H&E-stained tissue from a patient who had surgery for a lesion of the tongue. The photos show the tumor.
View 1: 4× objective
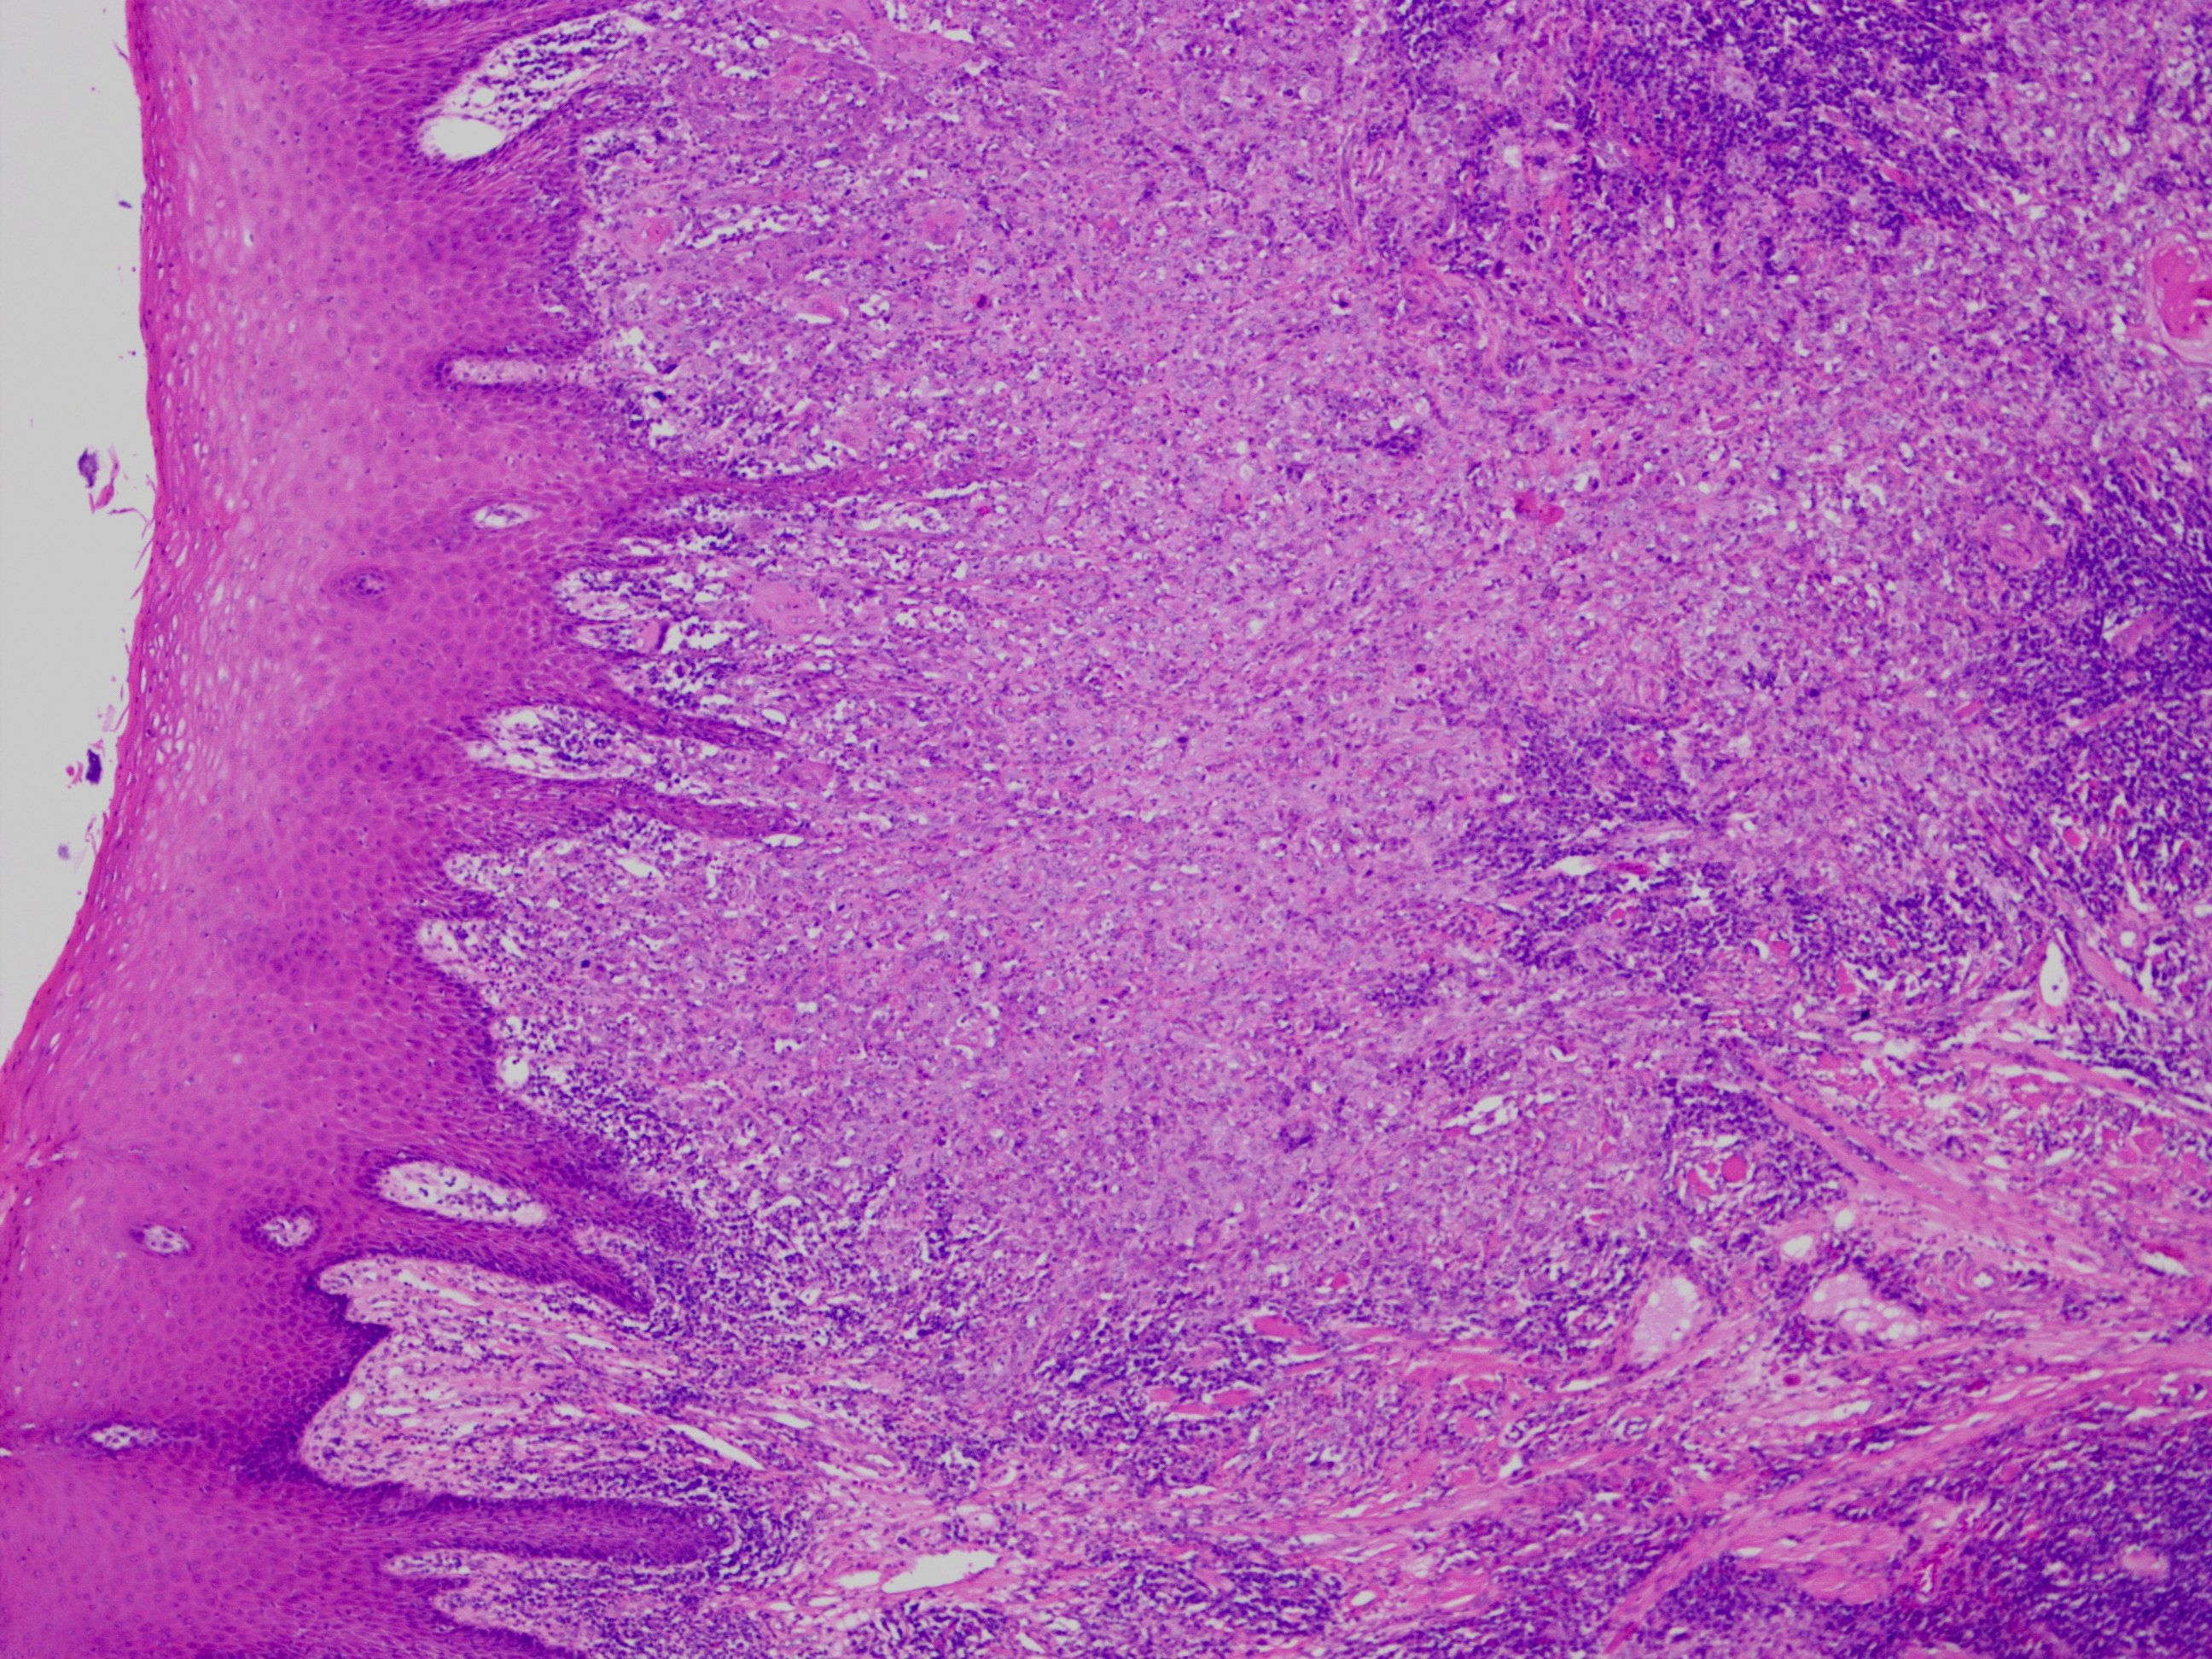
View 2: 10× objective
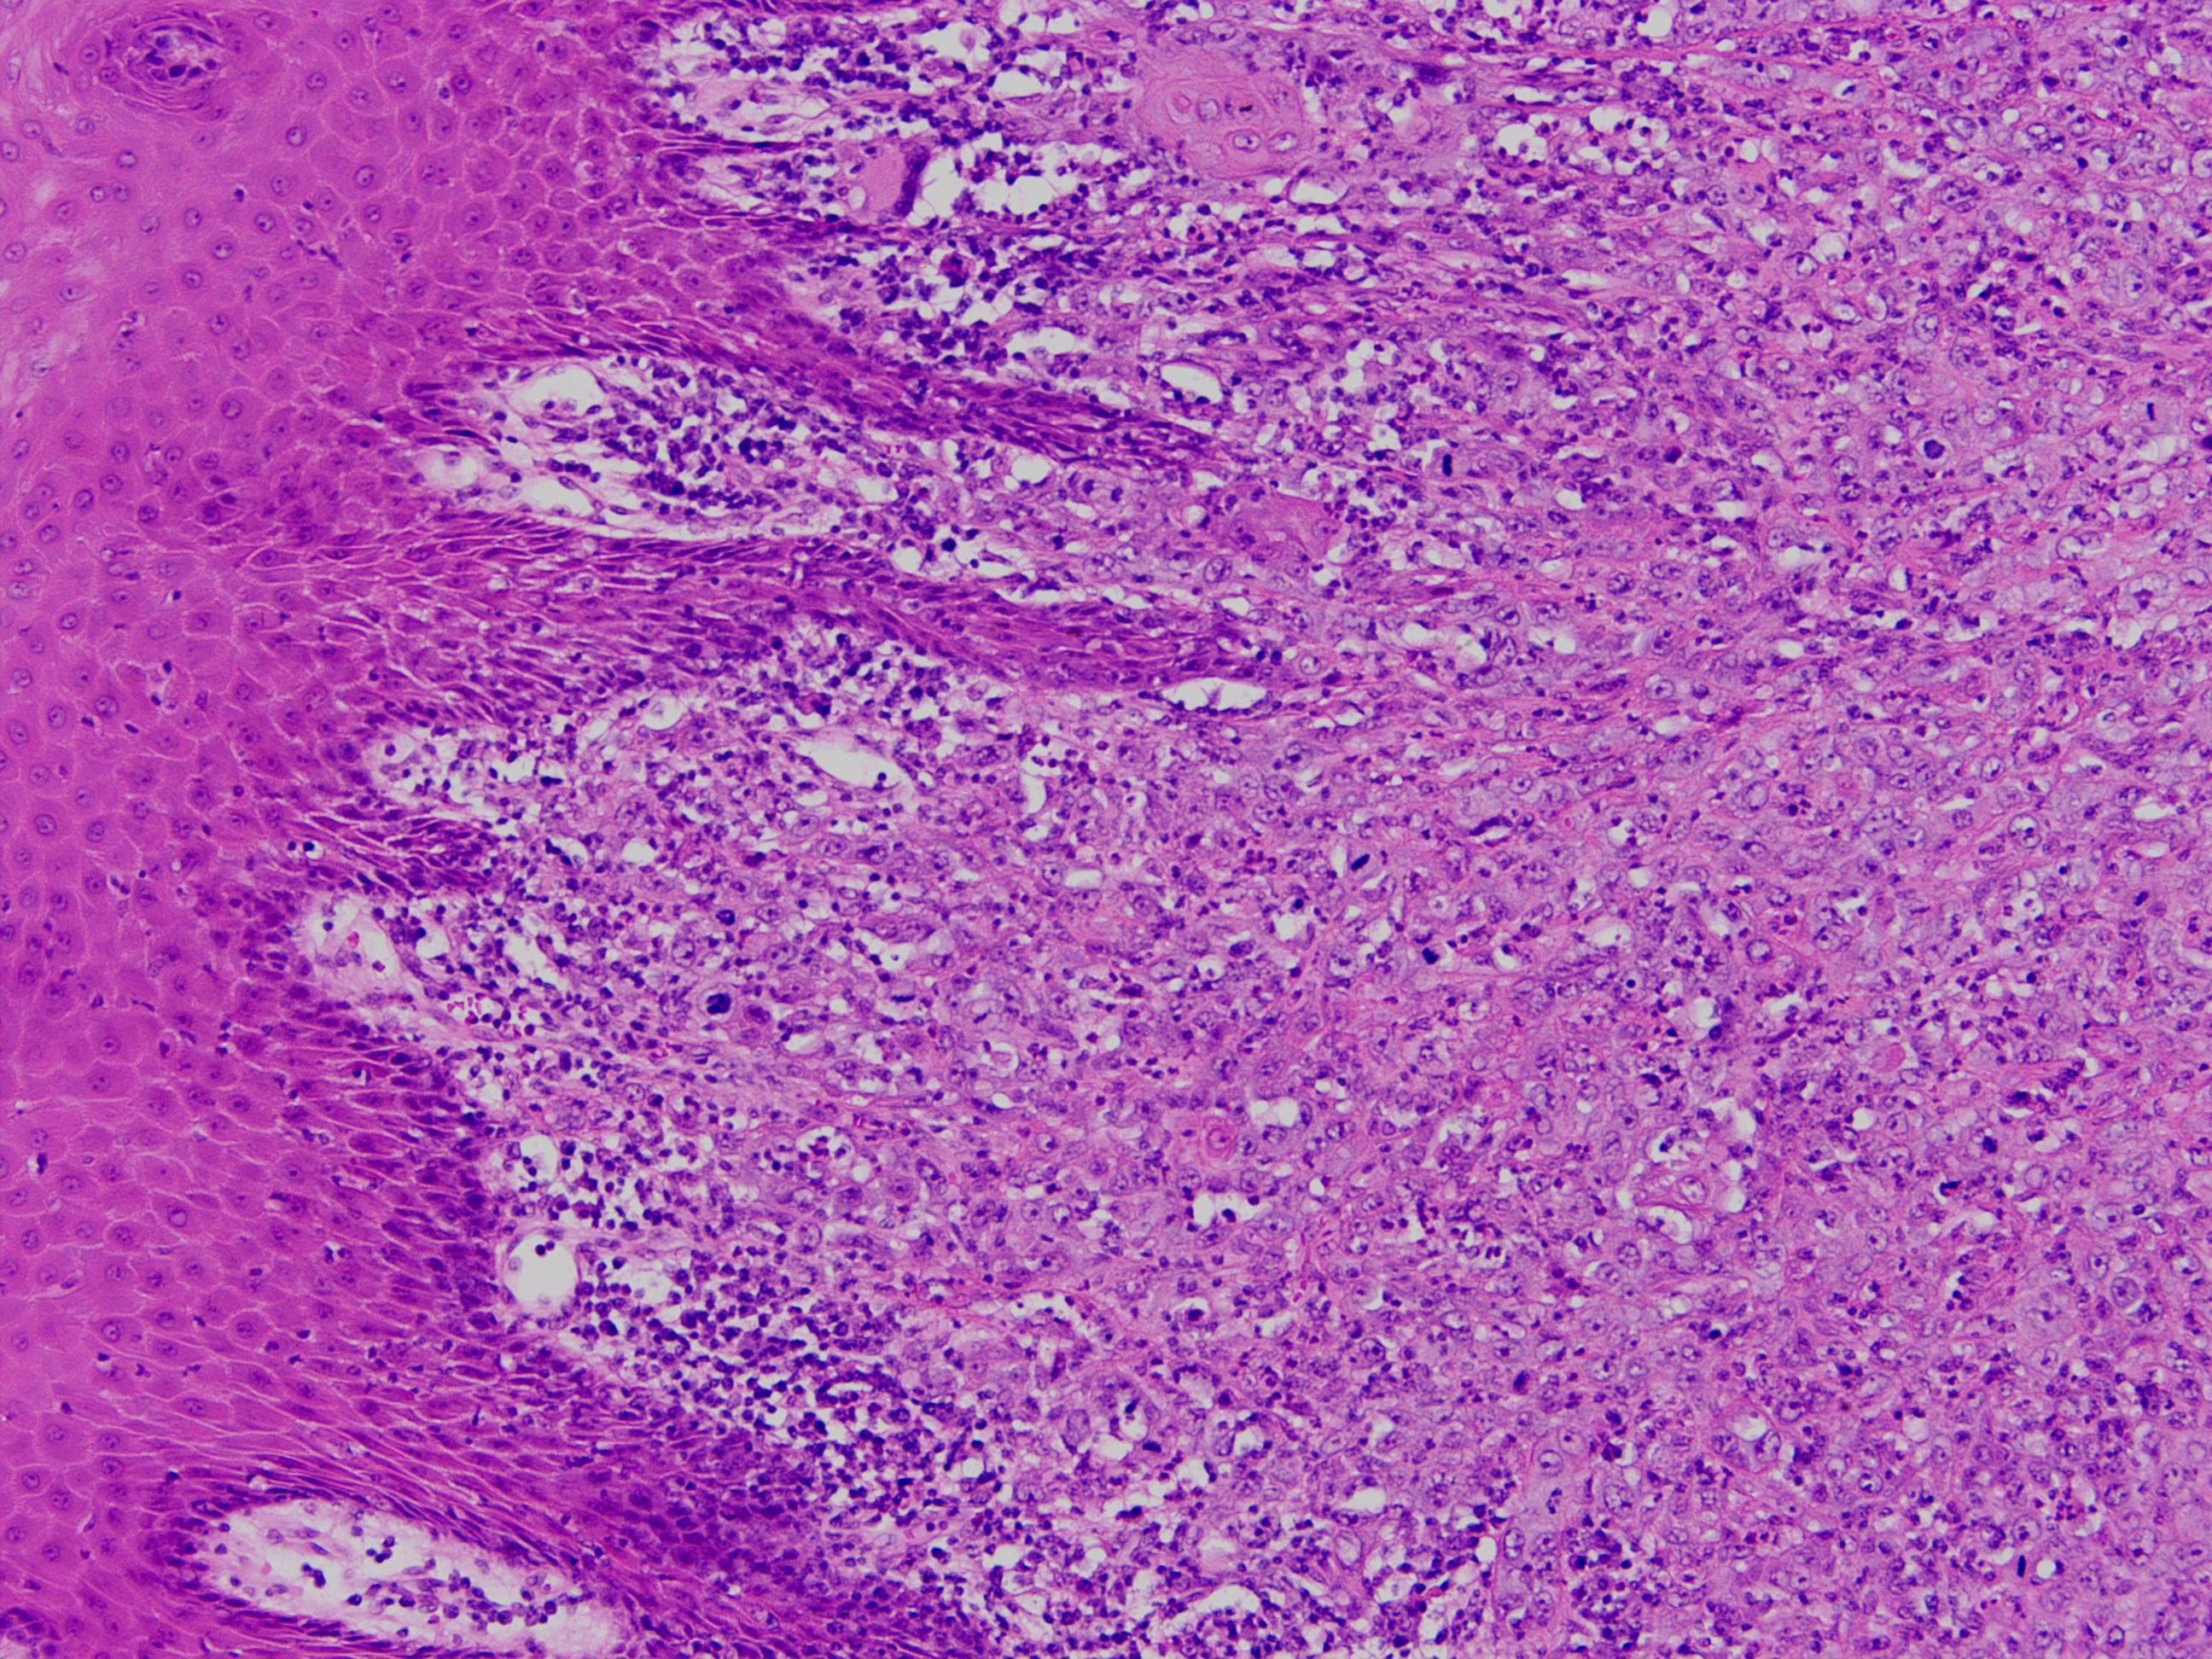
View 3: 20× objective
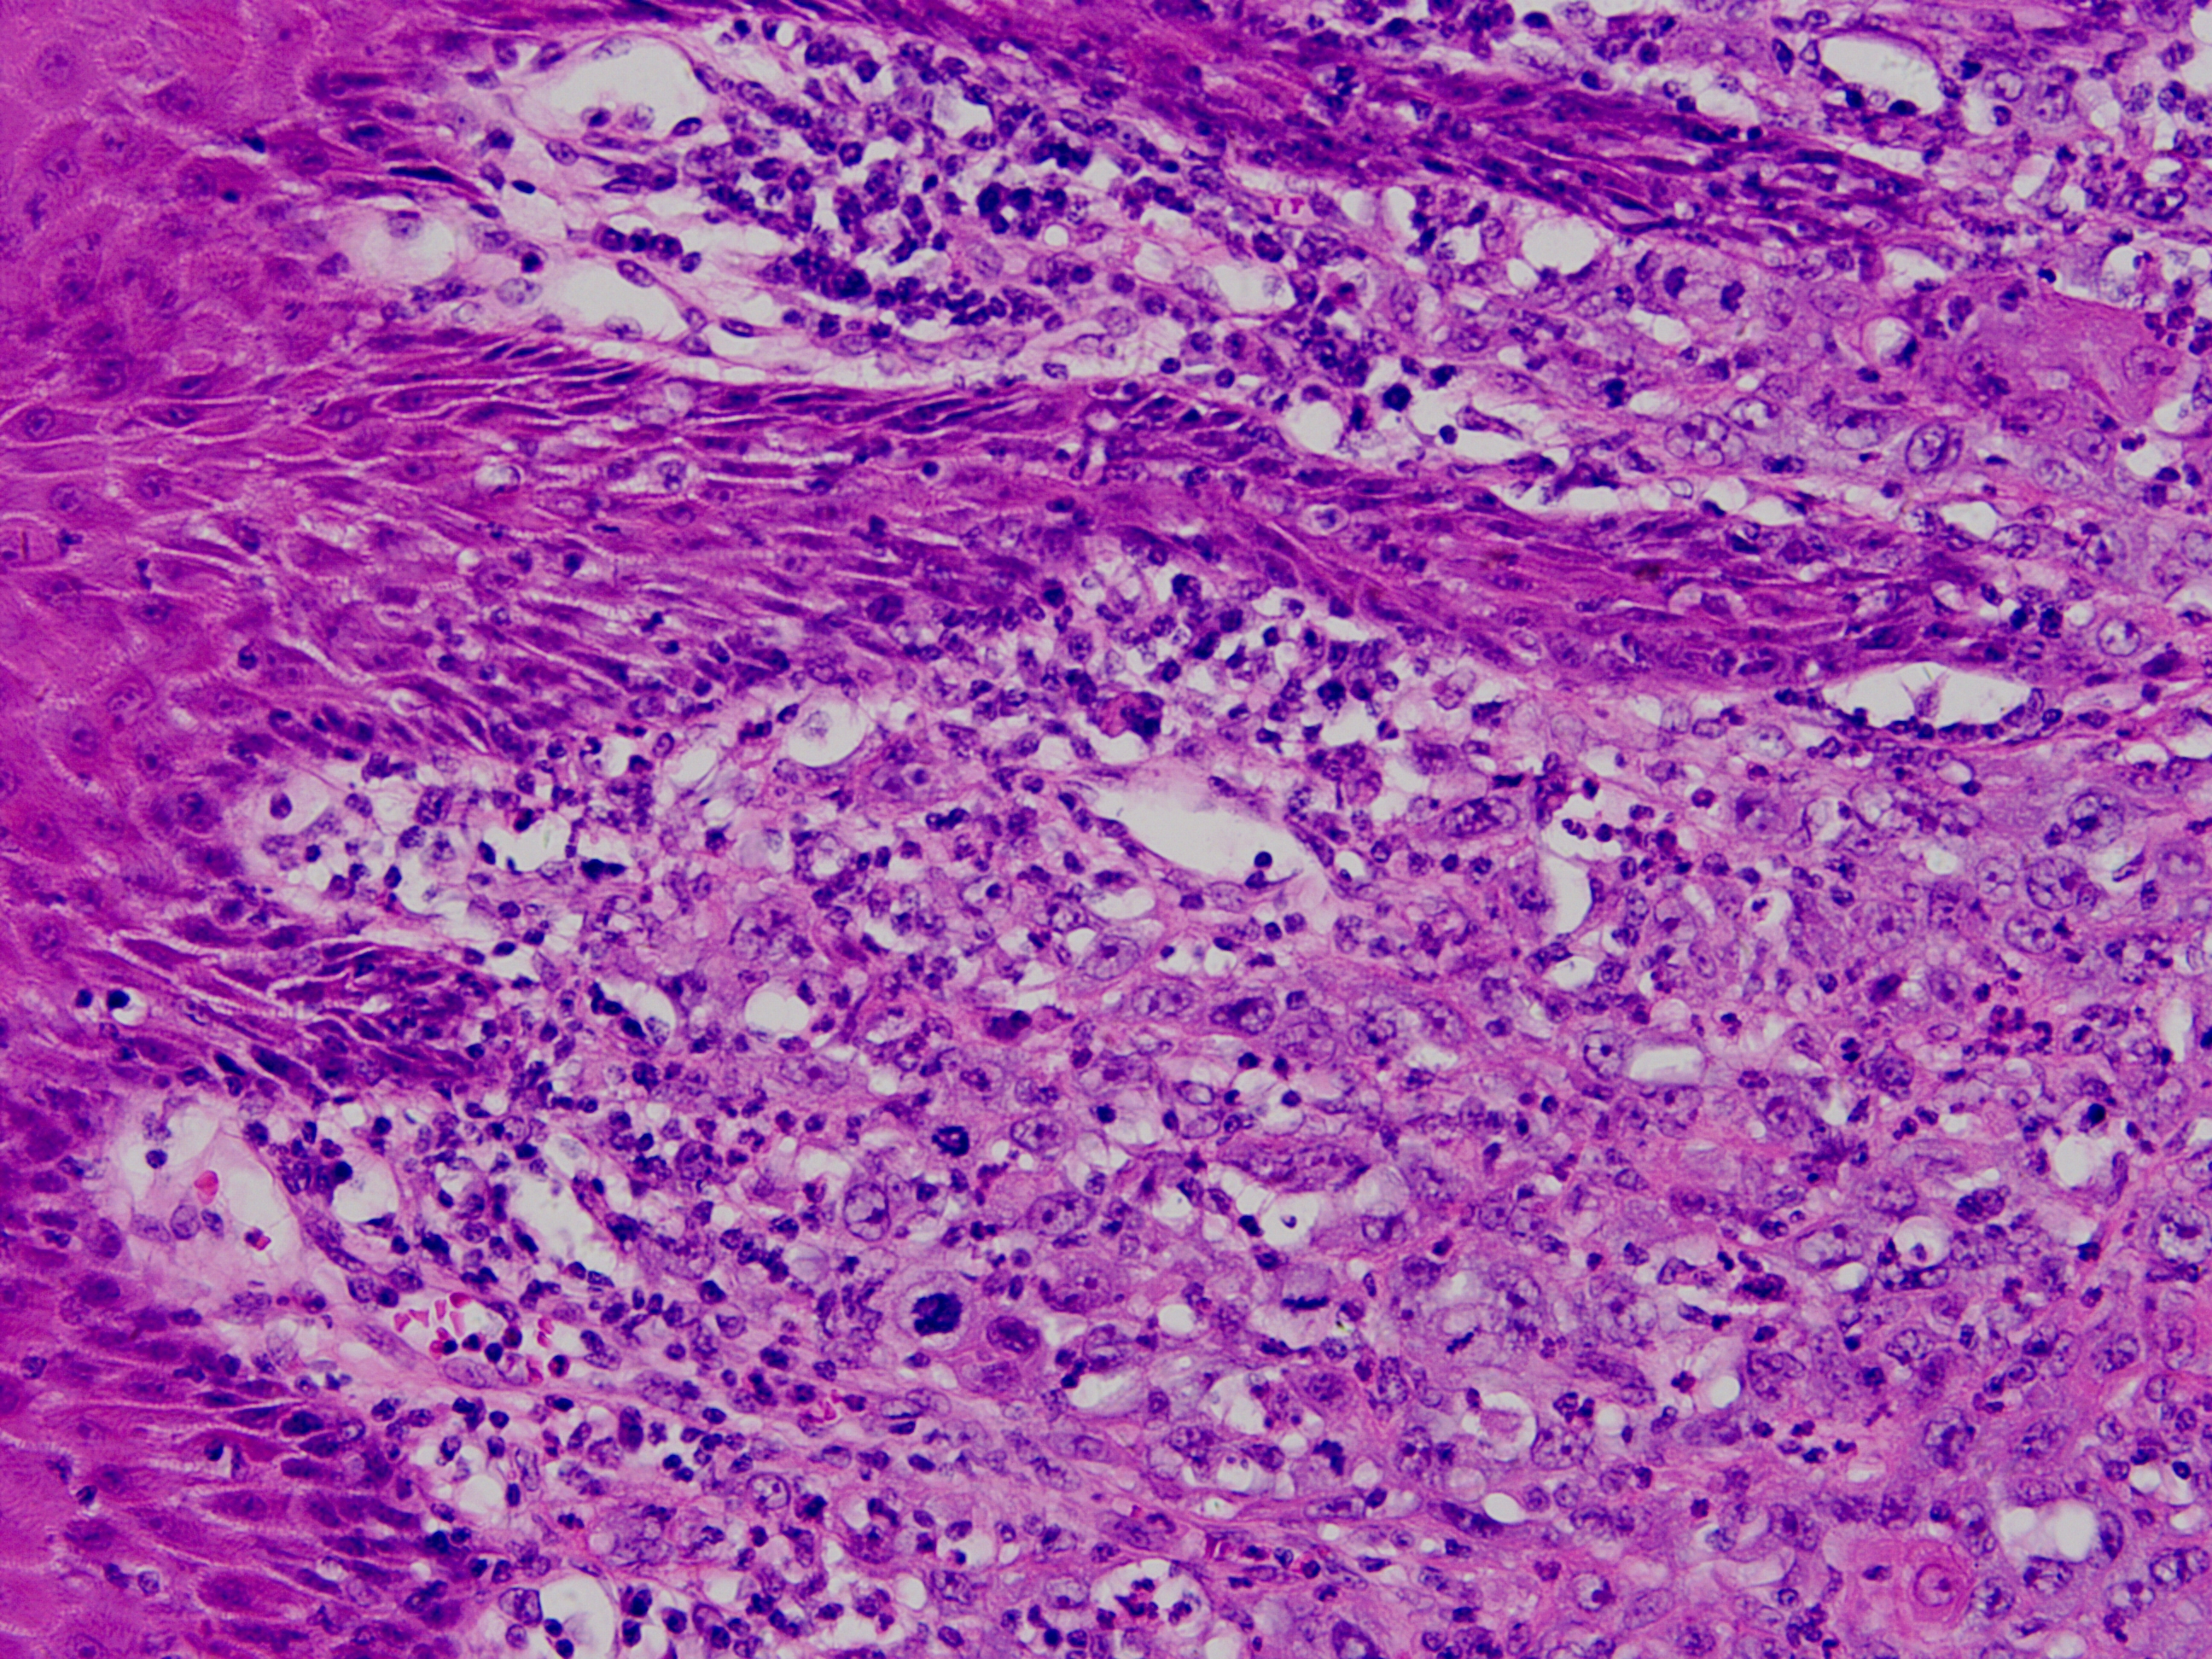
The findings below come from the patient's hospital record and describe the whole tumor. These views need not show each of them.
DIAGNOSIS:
Poorly differentiated oral squamous cell carcinoma.
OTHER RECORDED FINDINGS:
The patient's record lists lymph node metastasis. The record shows no vascular invasion or perineural invasion. The record gives the surgical margin as negative.